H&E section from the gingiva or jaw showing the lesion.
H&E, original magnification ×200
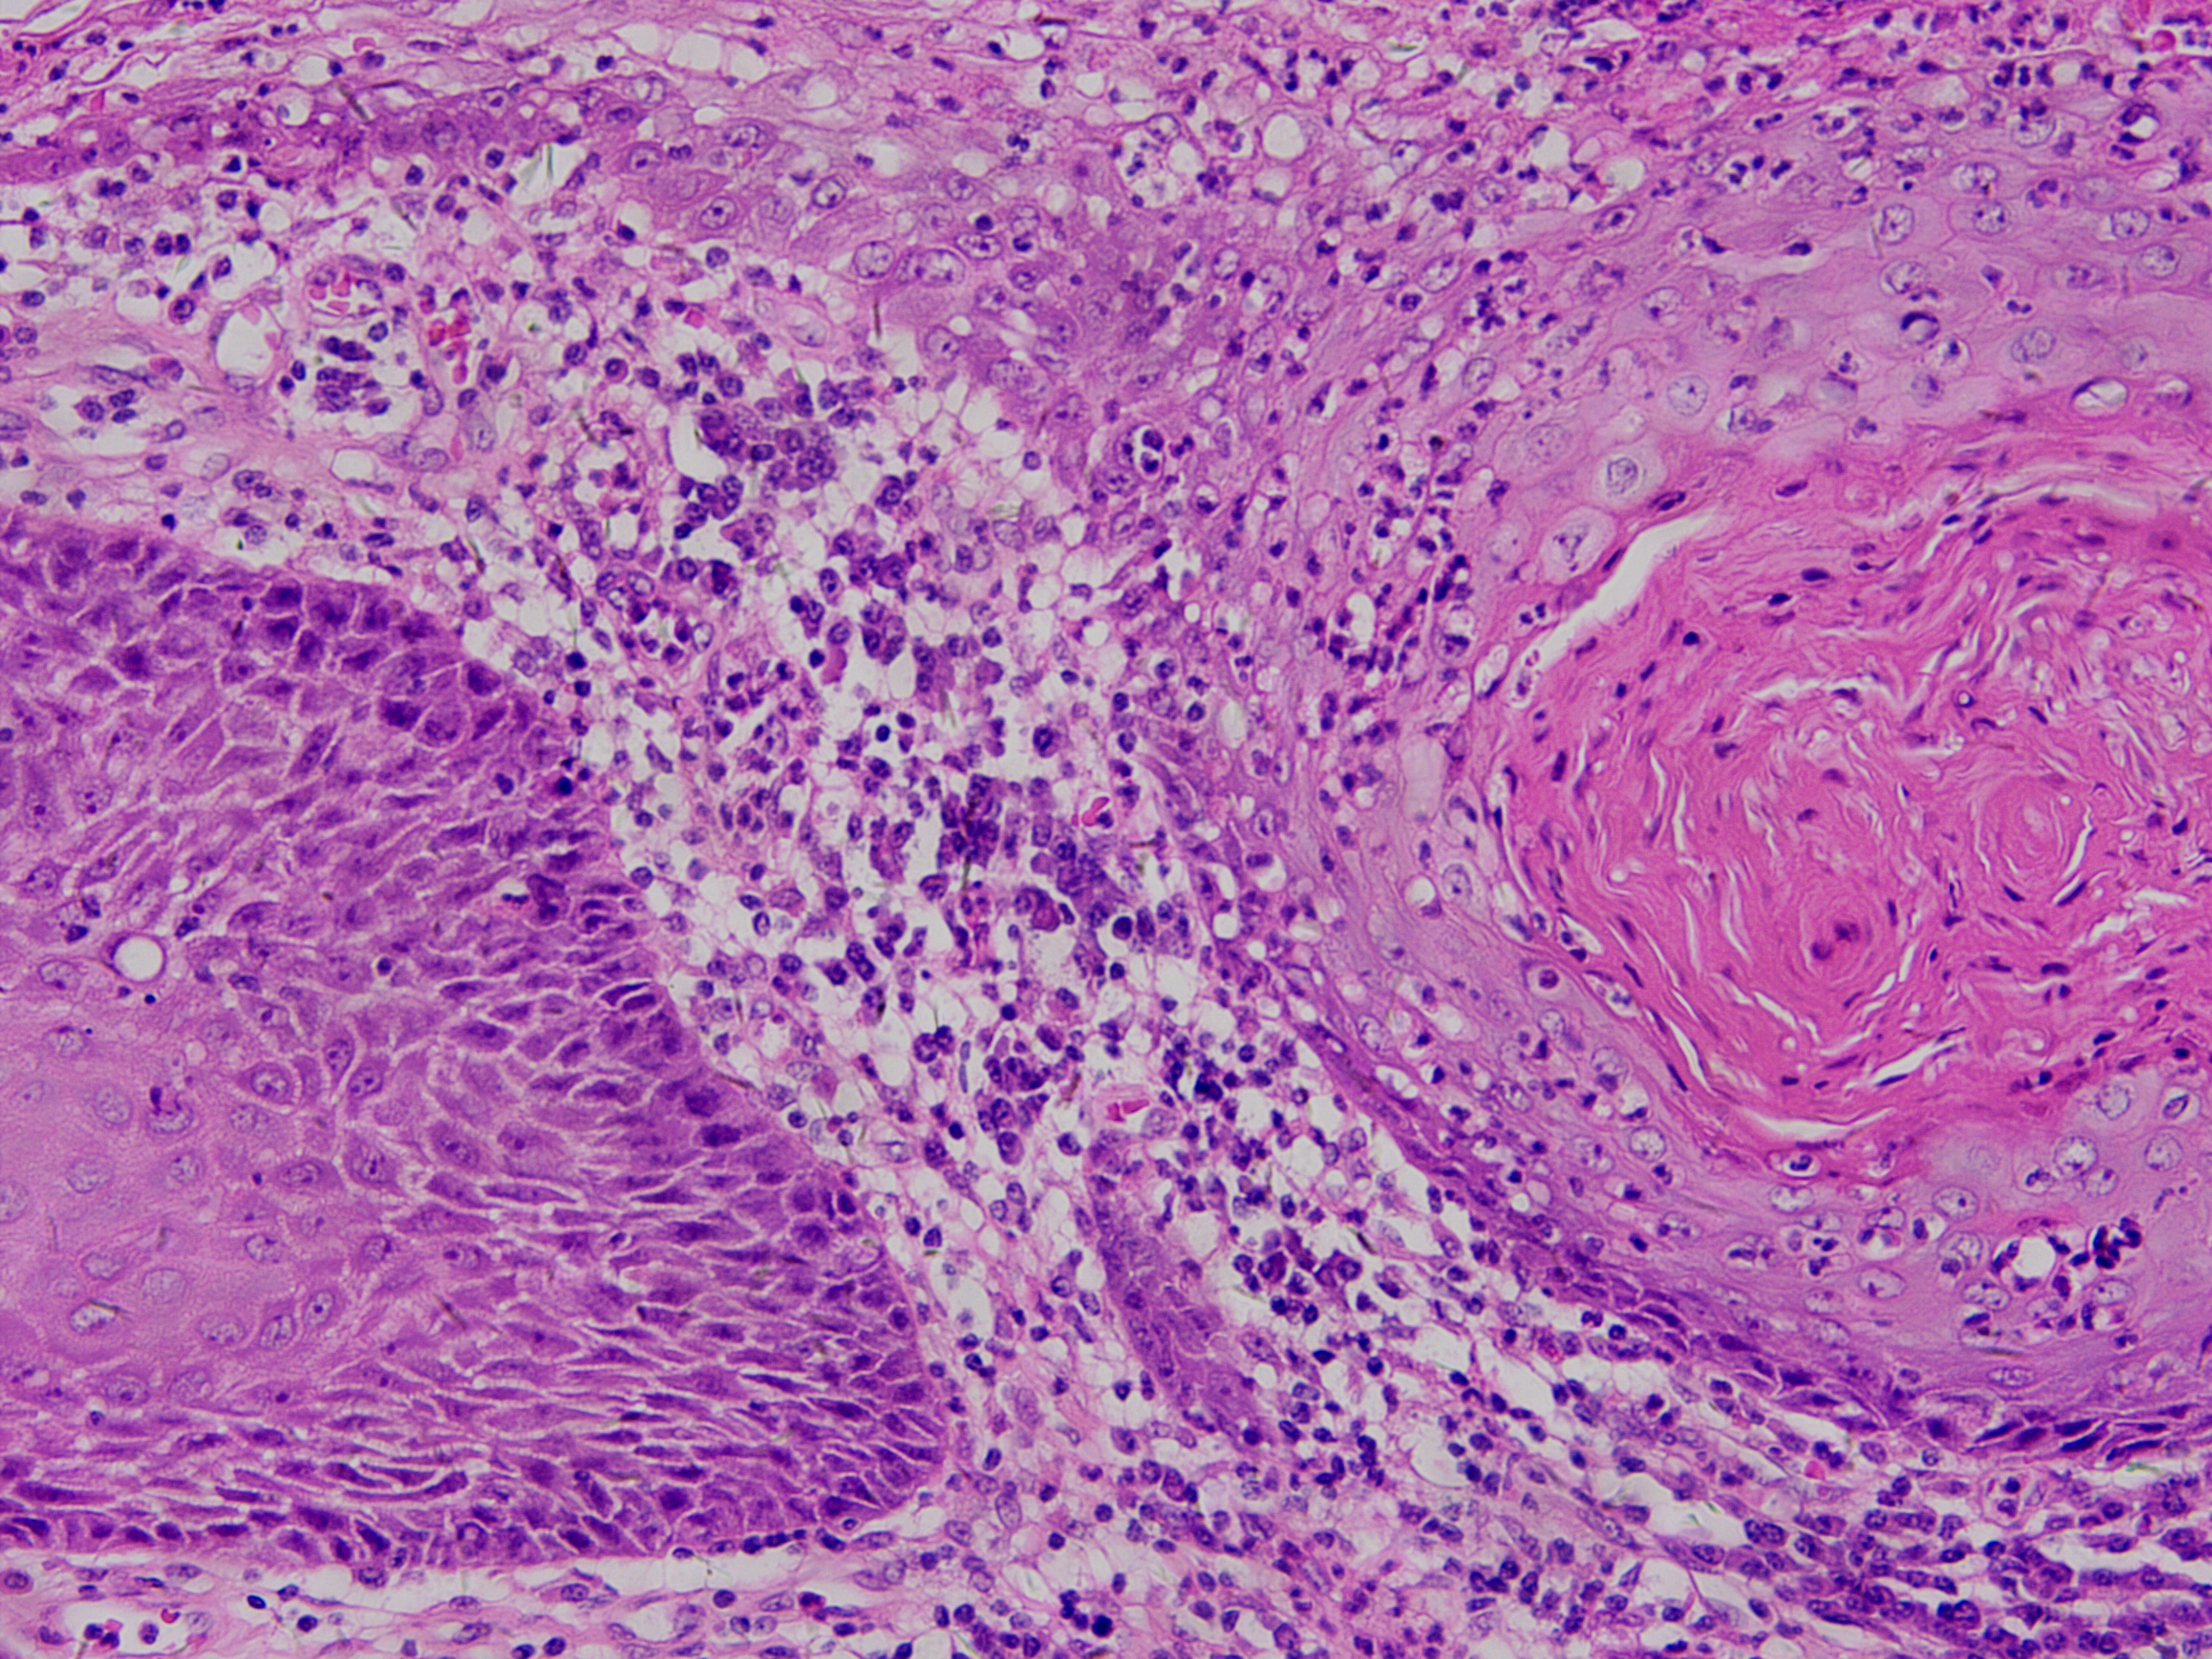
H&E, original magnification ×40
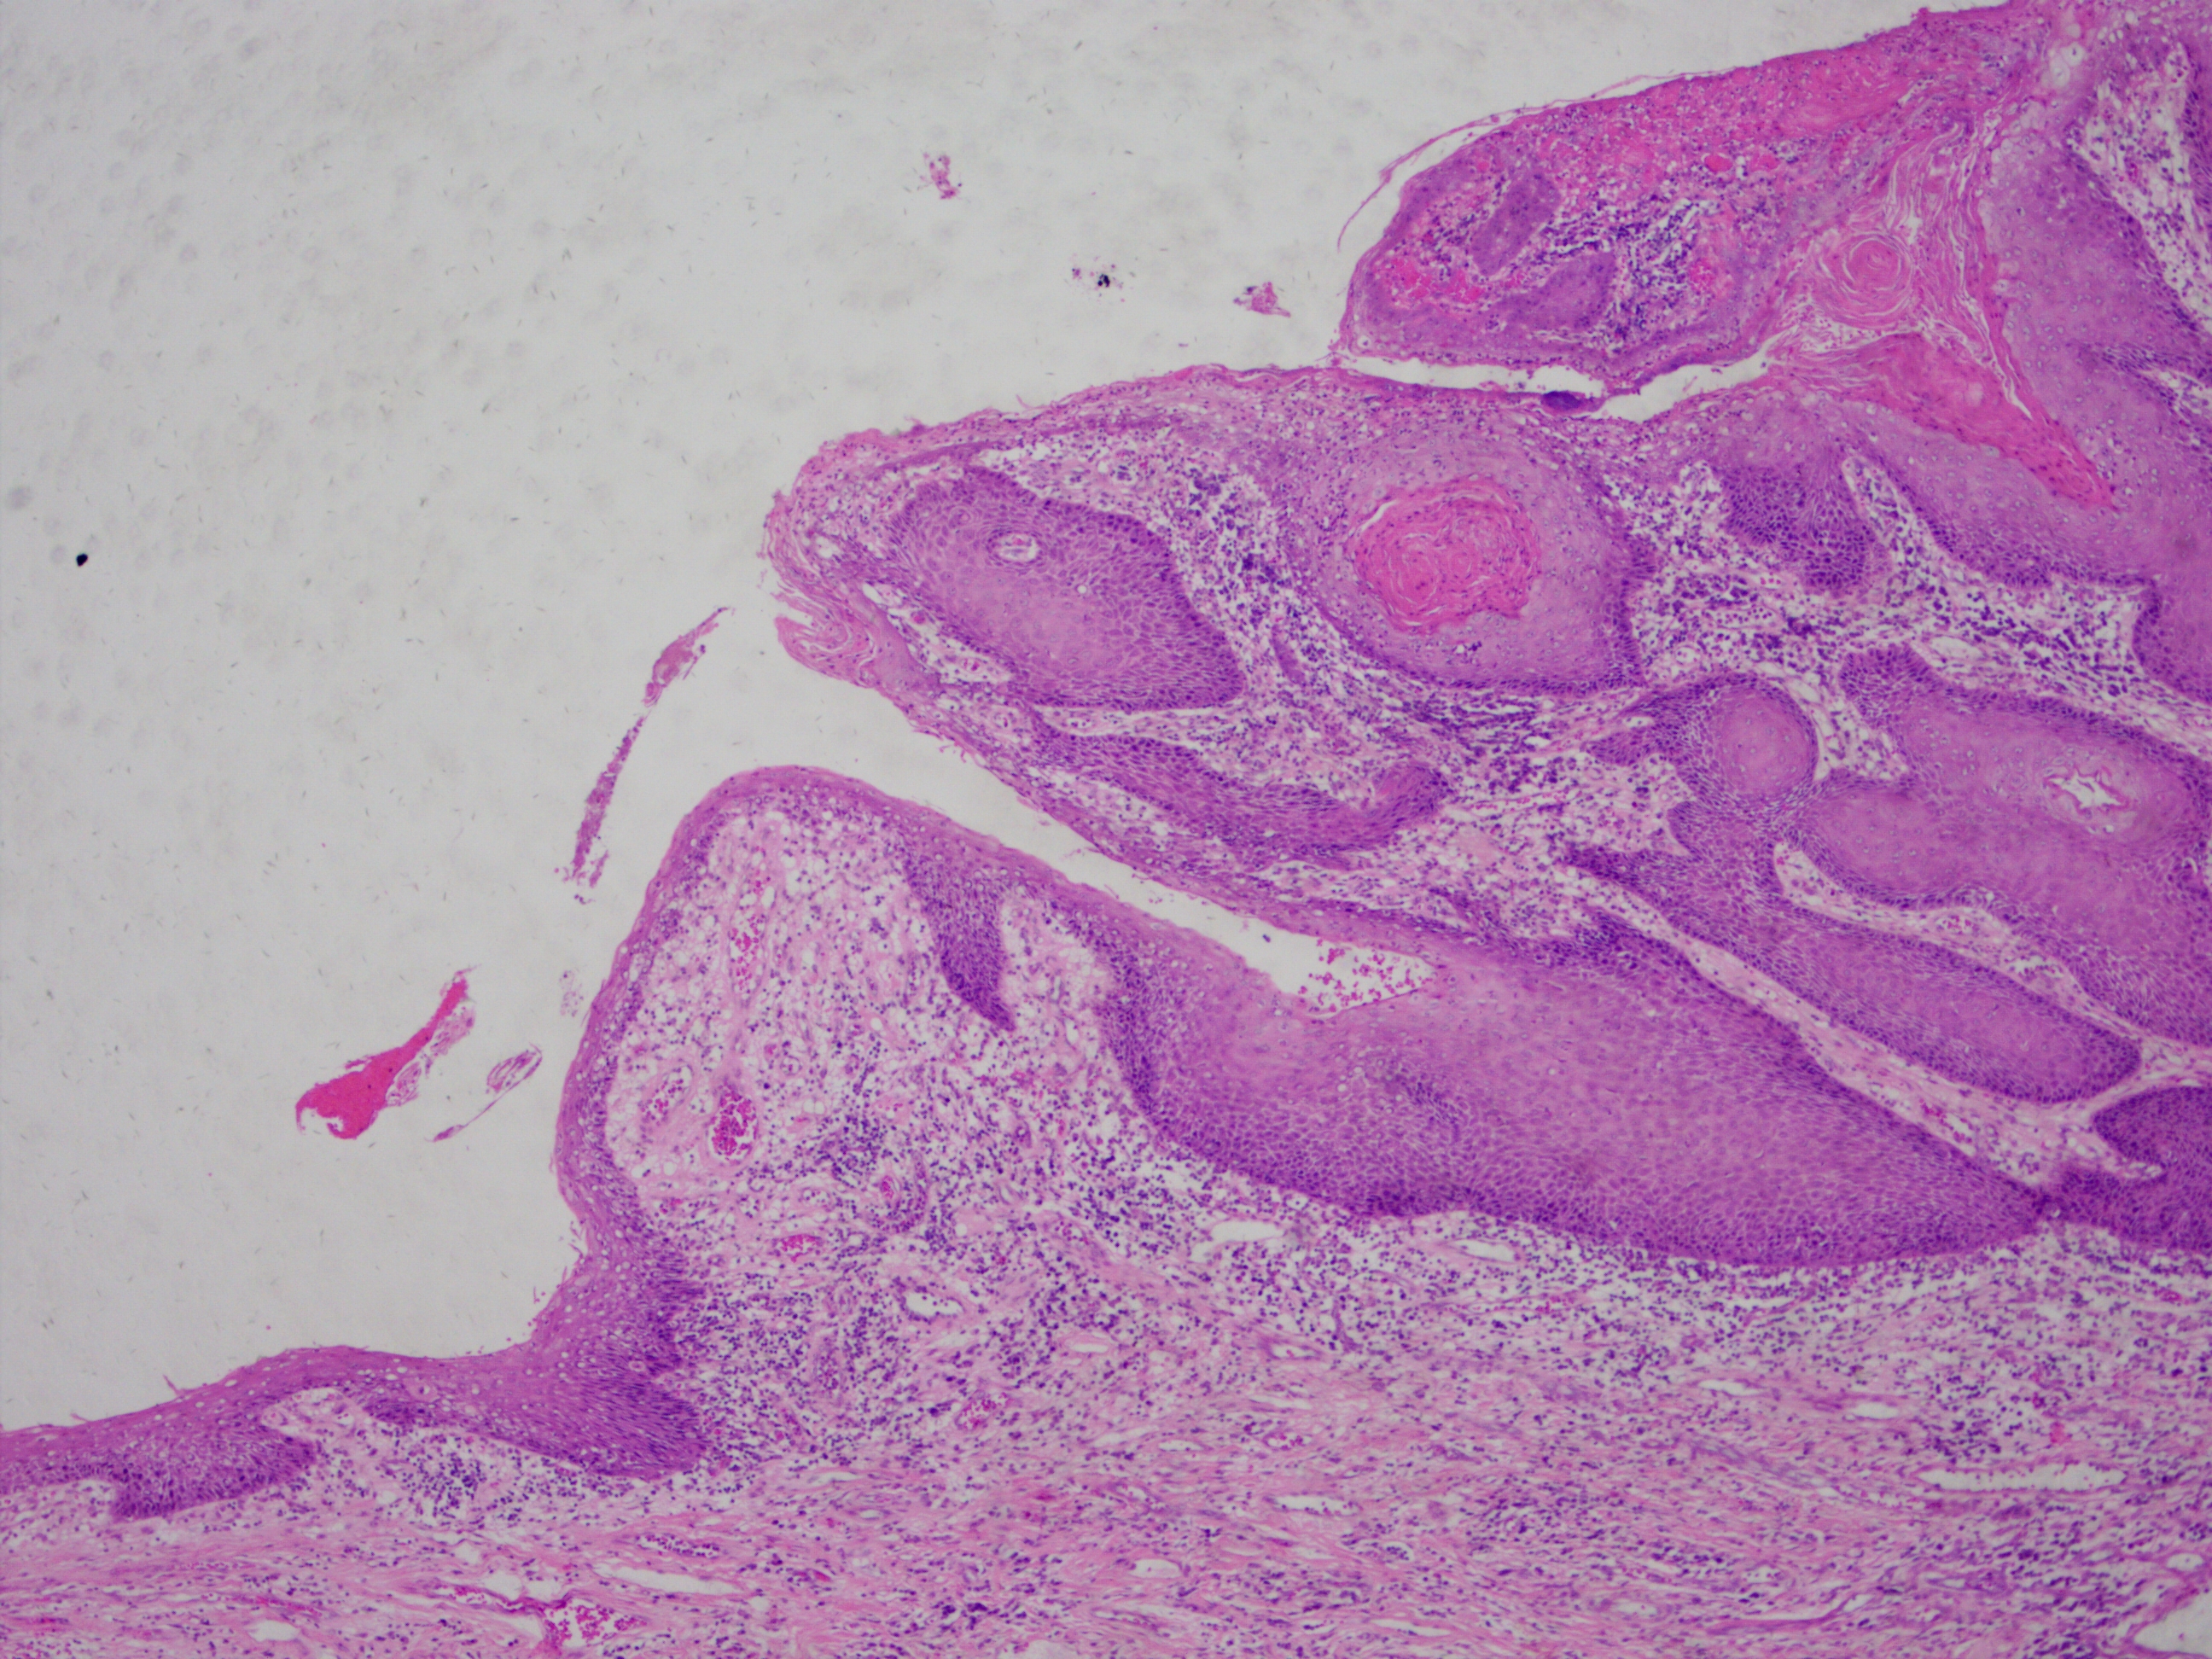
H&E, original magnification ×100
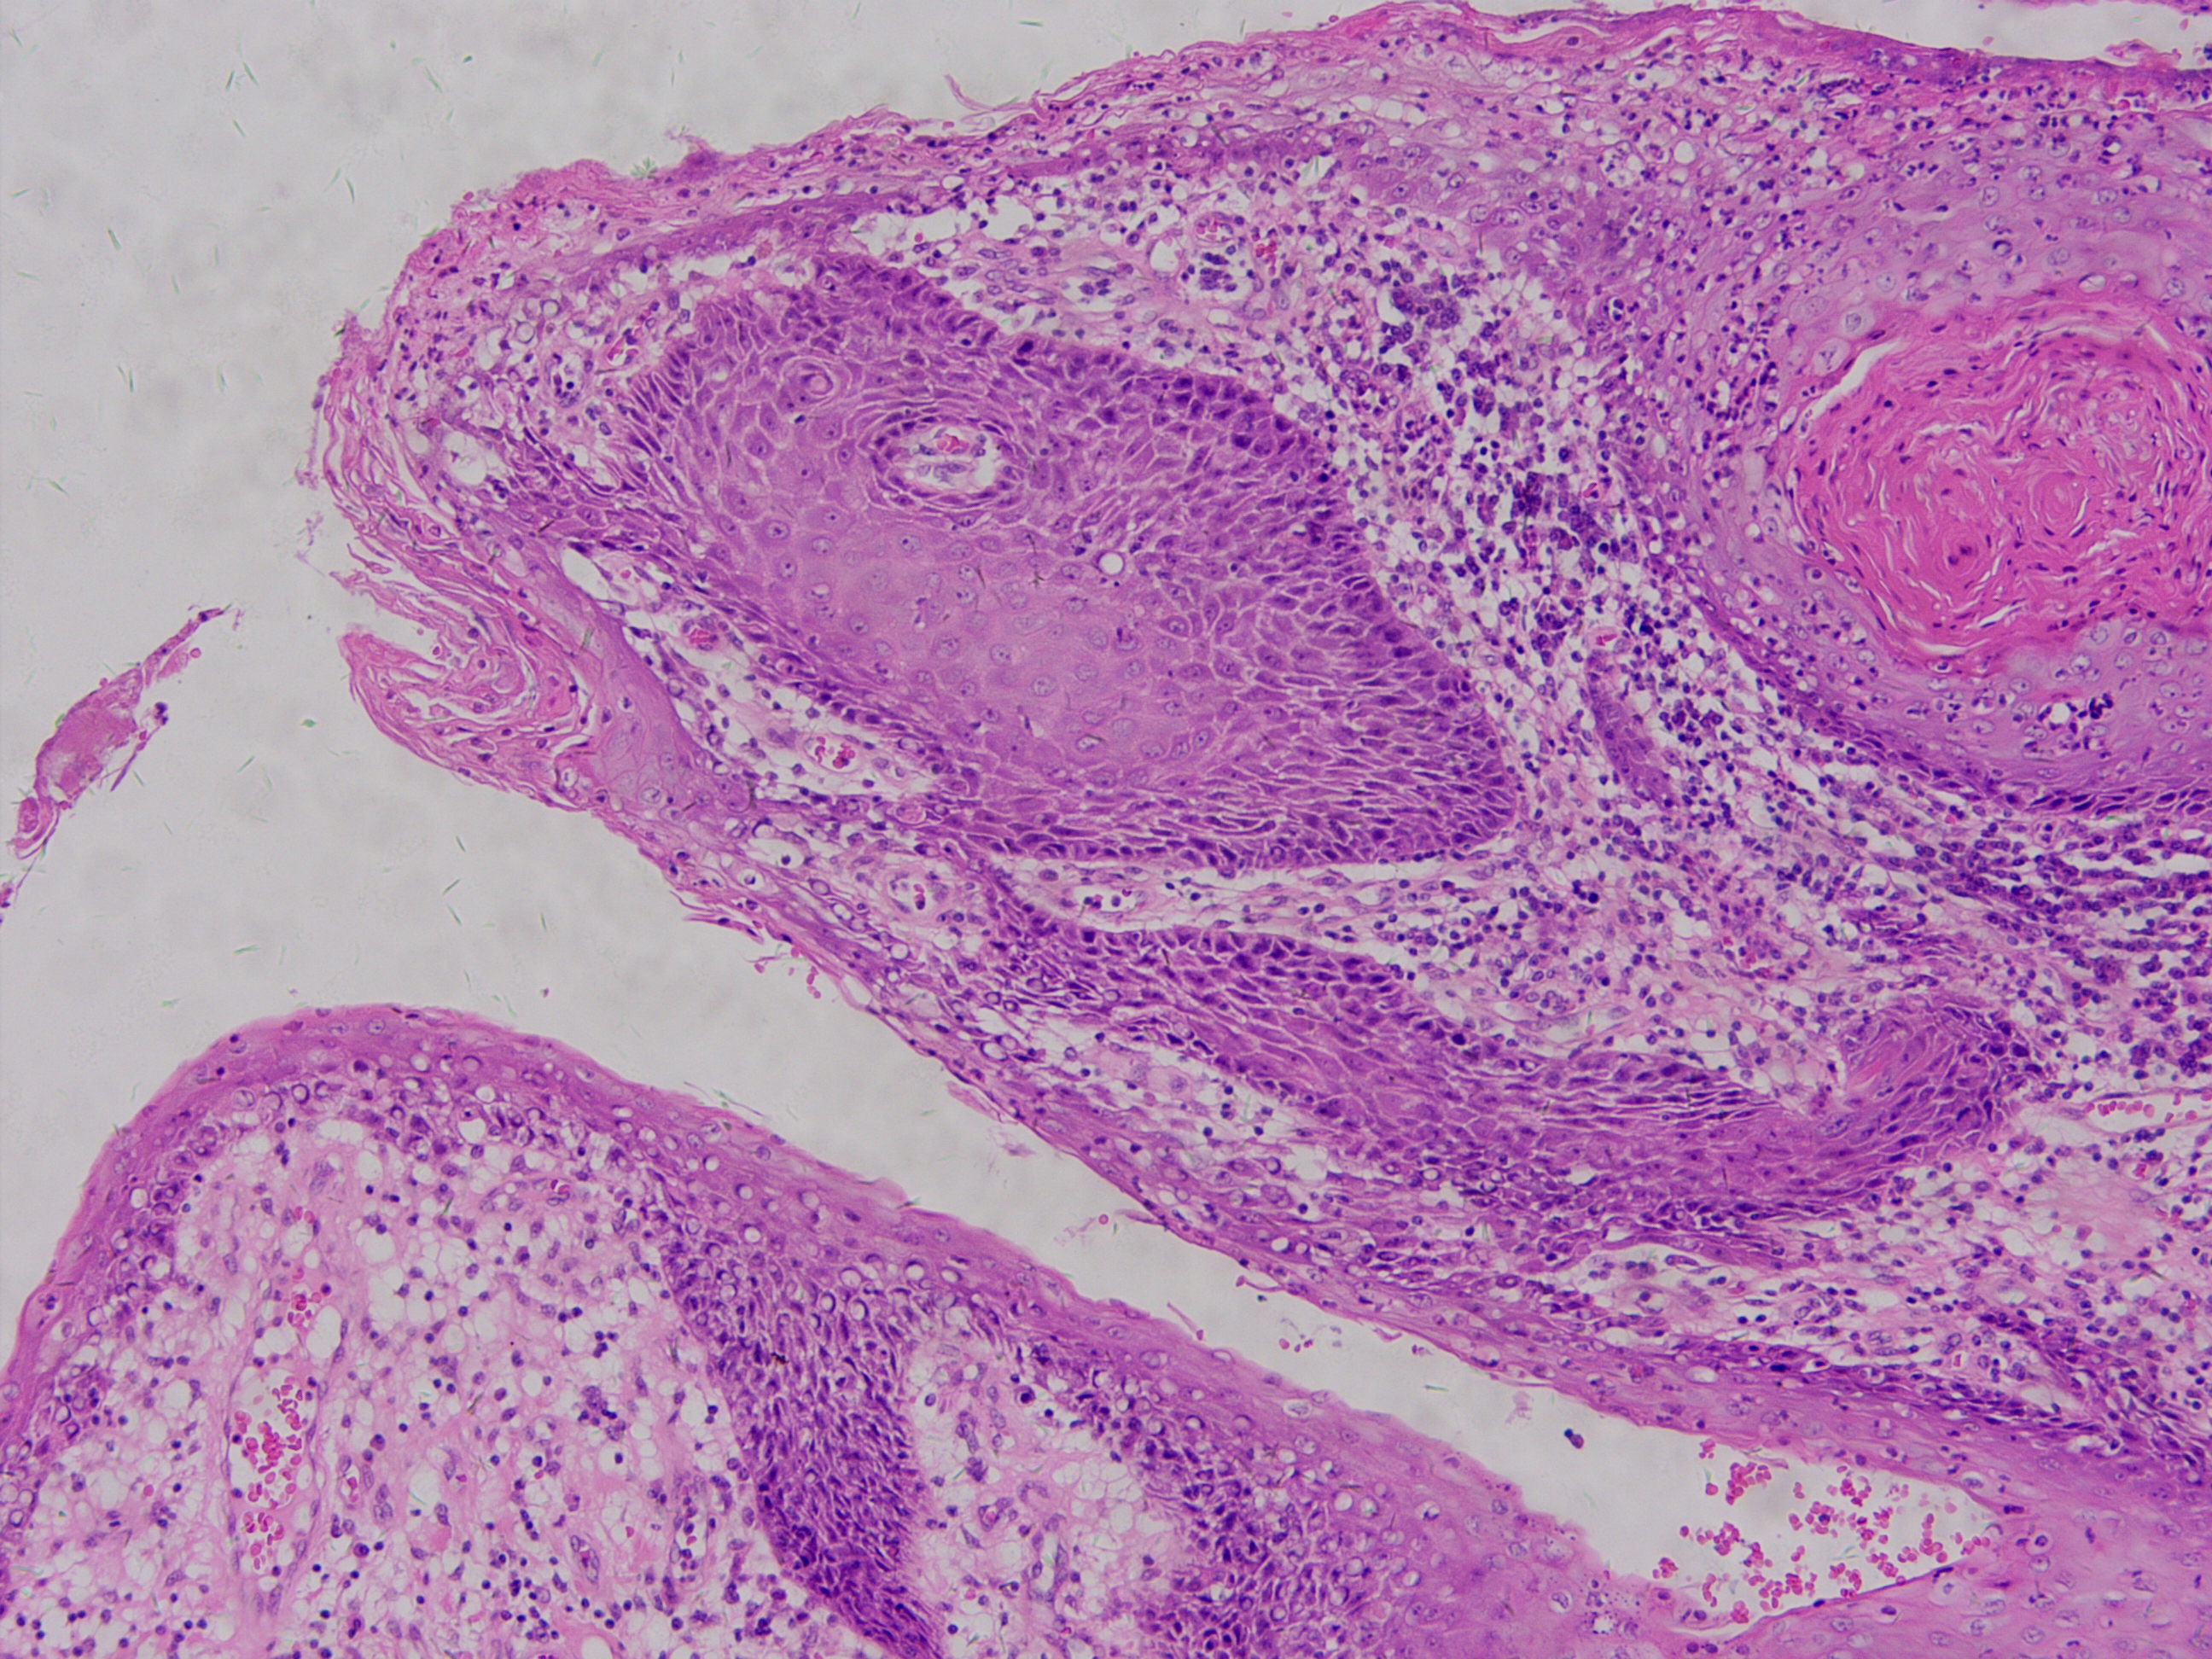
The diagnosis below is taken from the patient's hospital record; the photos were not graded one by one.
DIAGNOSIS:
Squamous cell carcinoma, well differentiated.